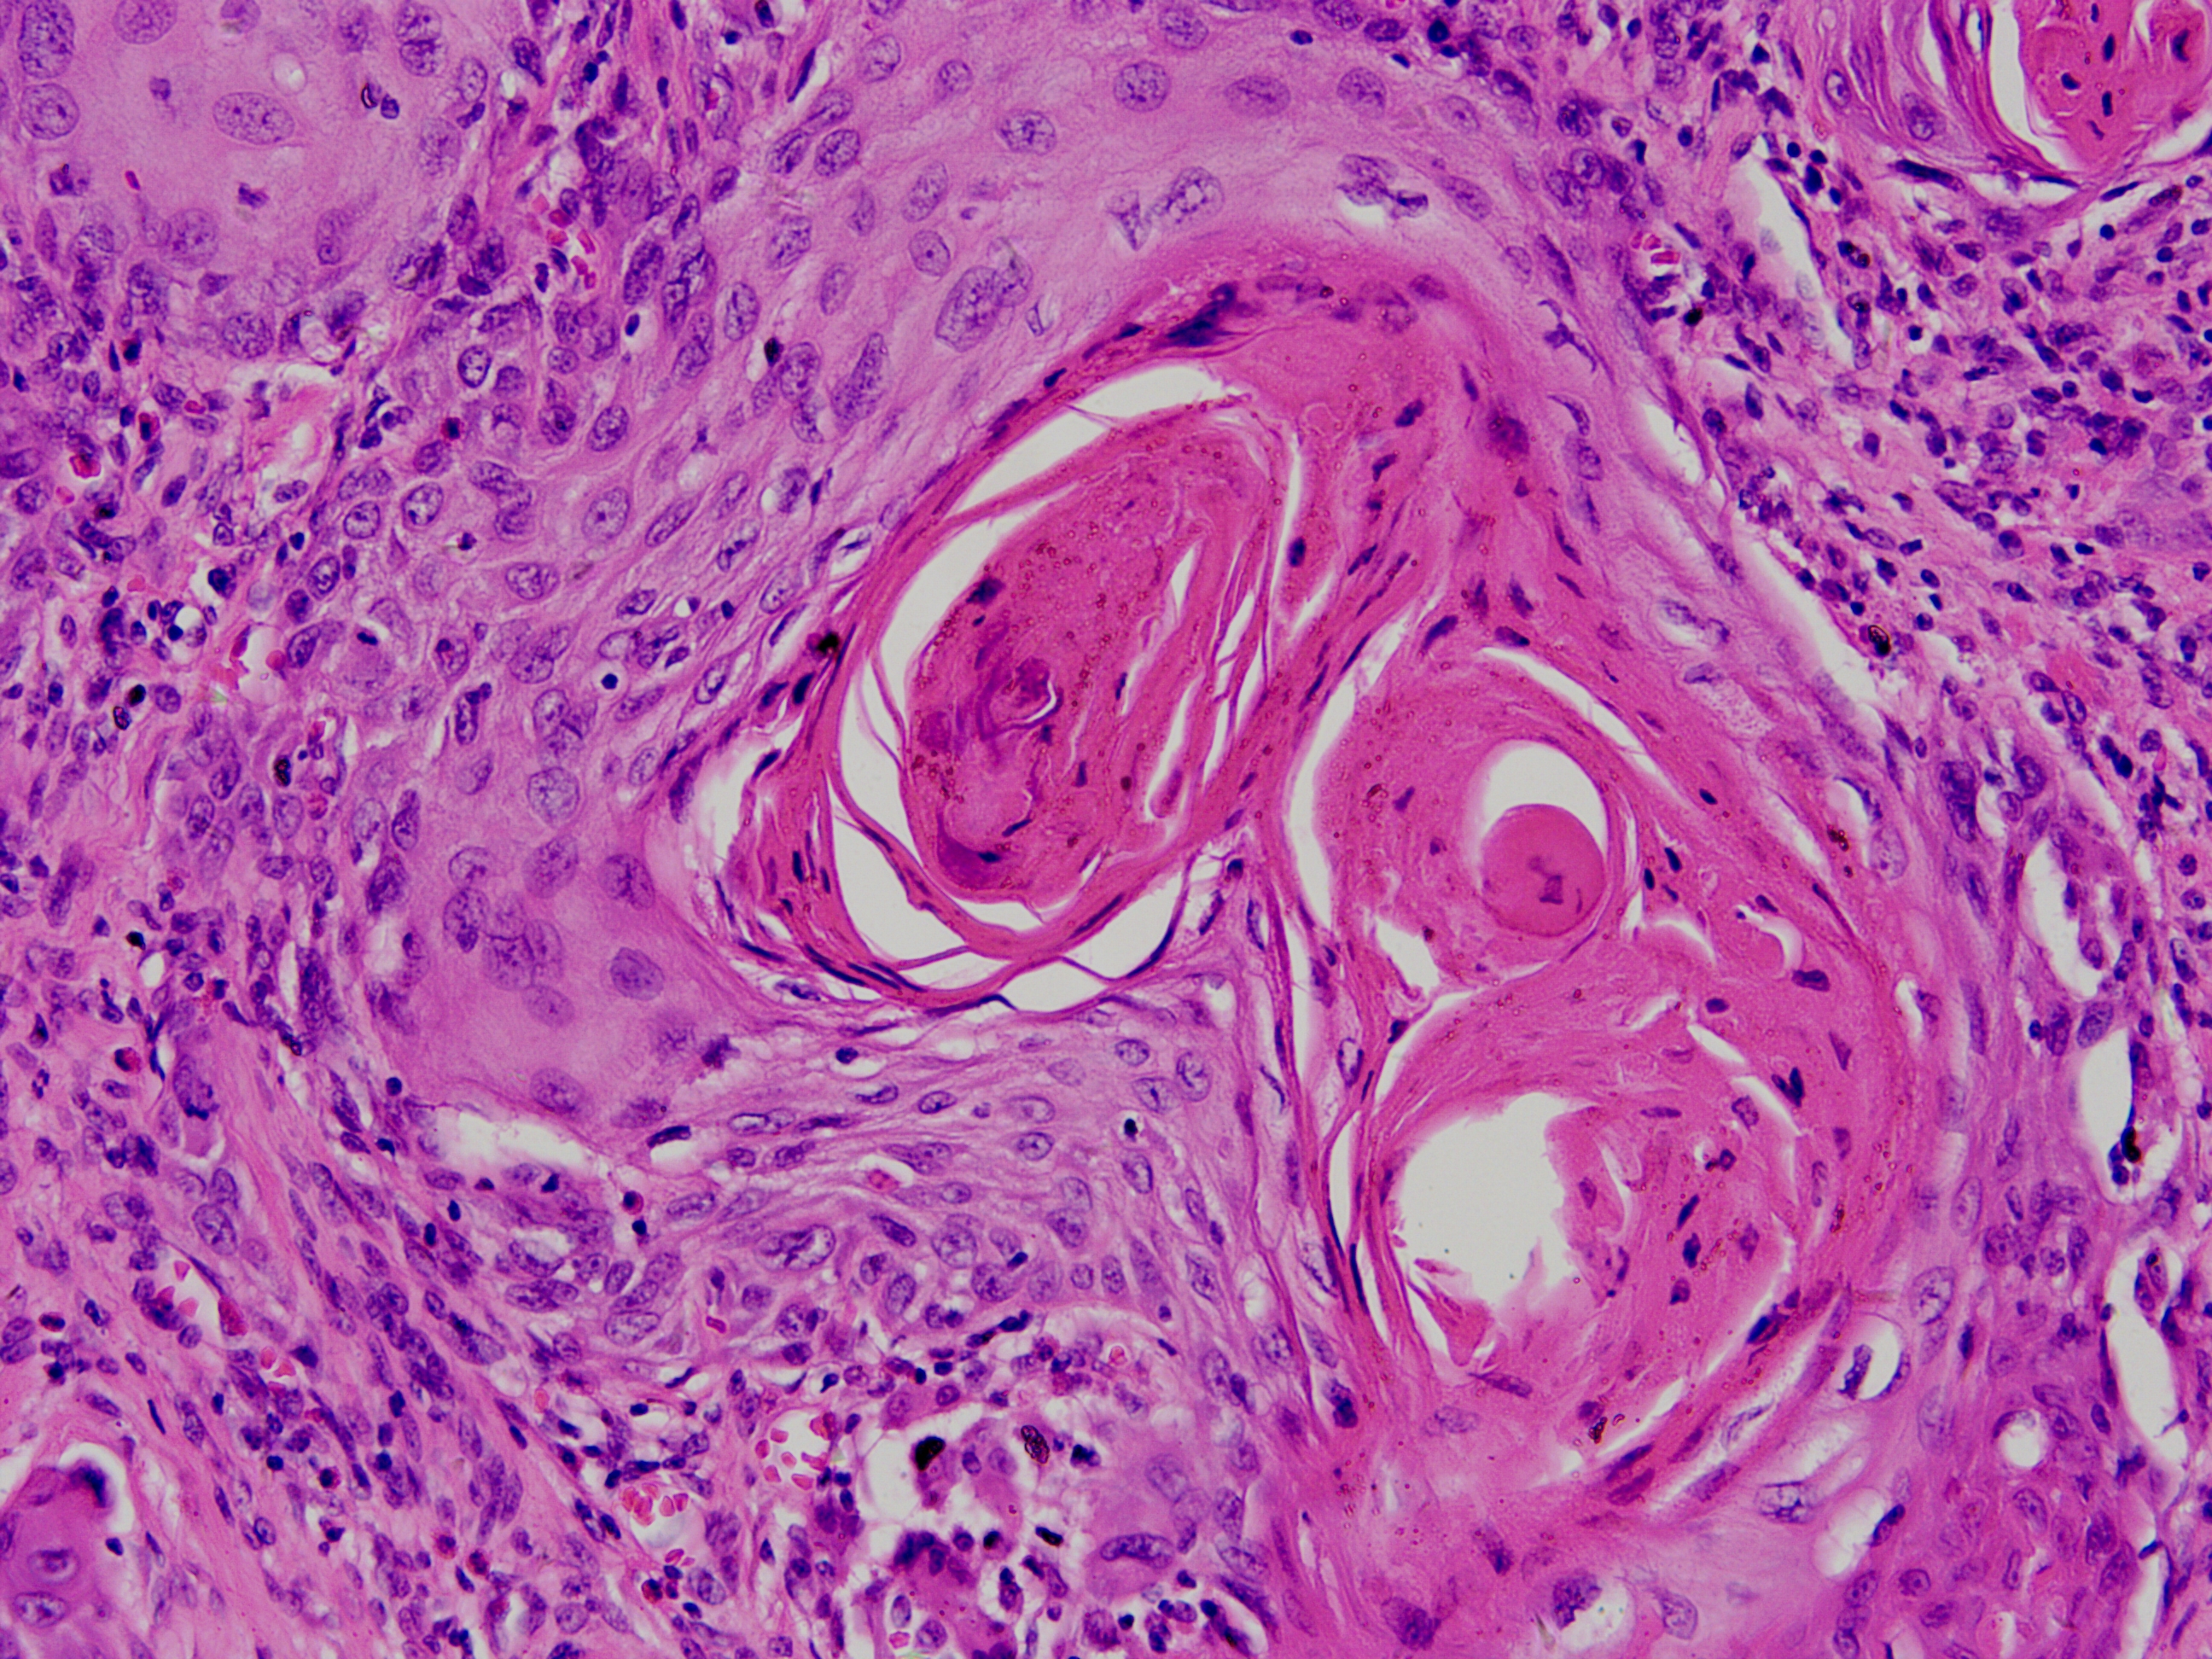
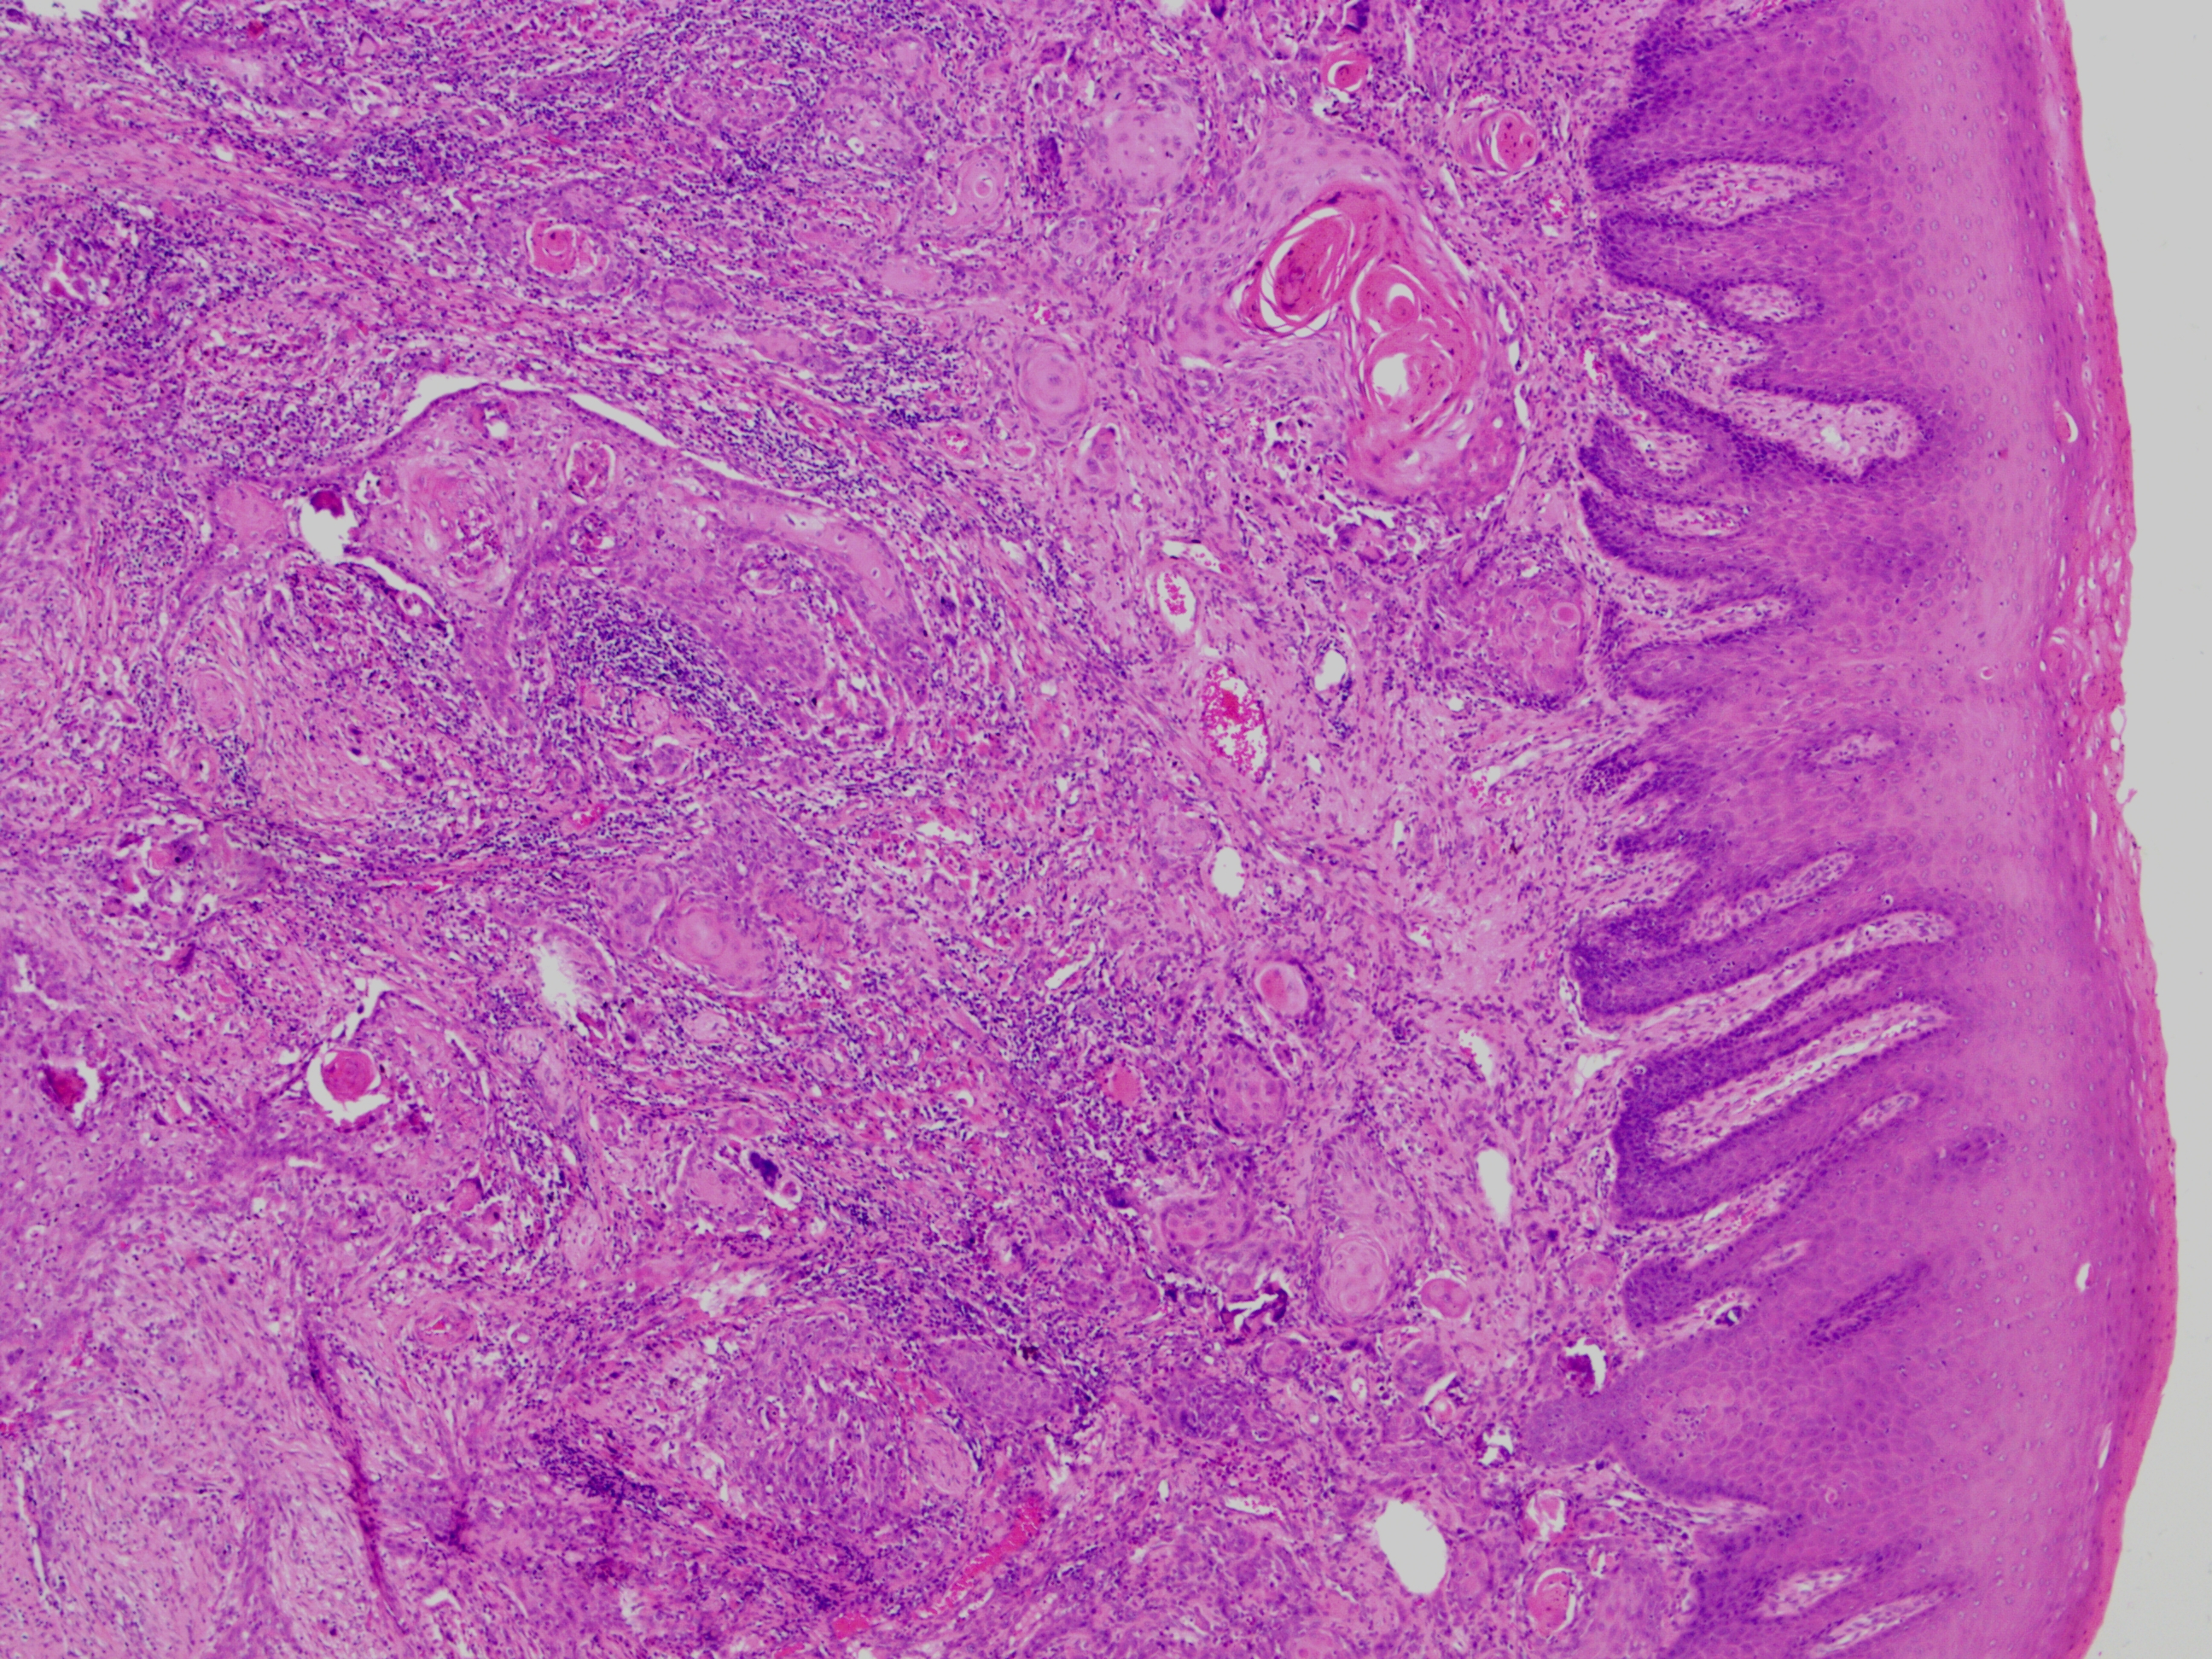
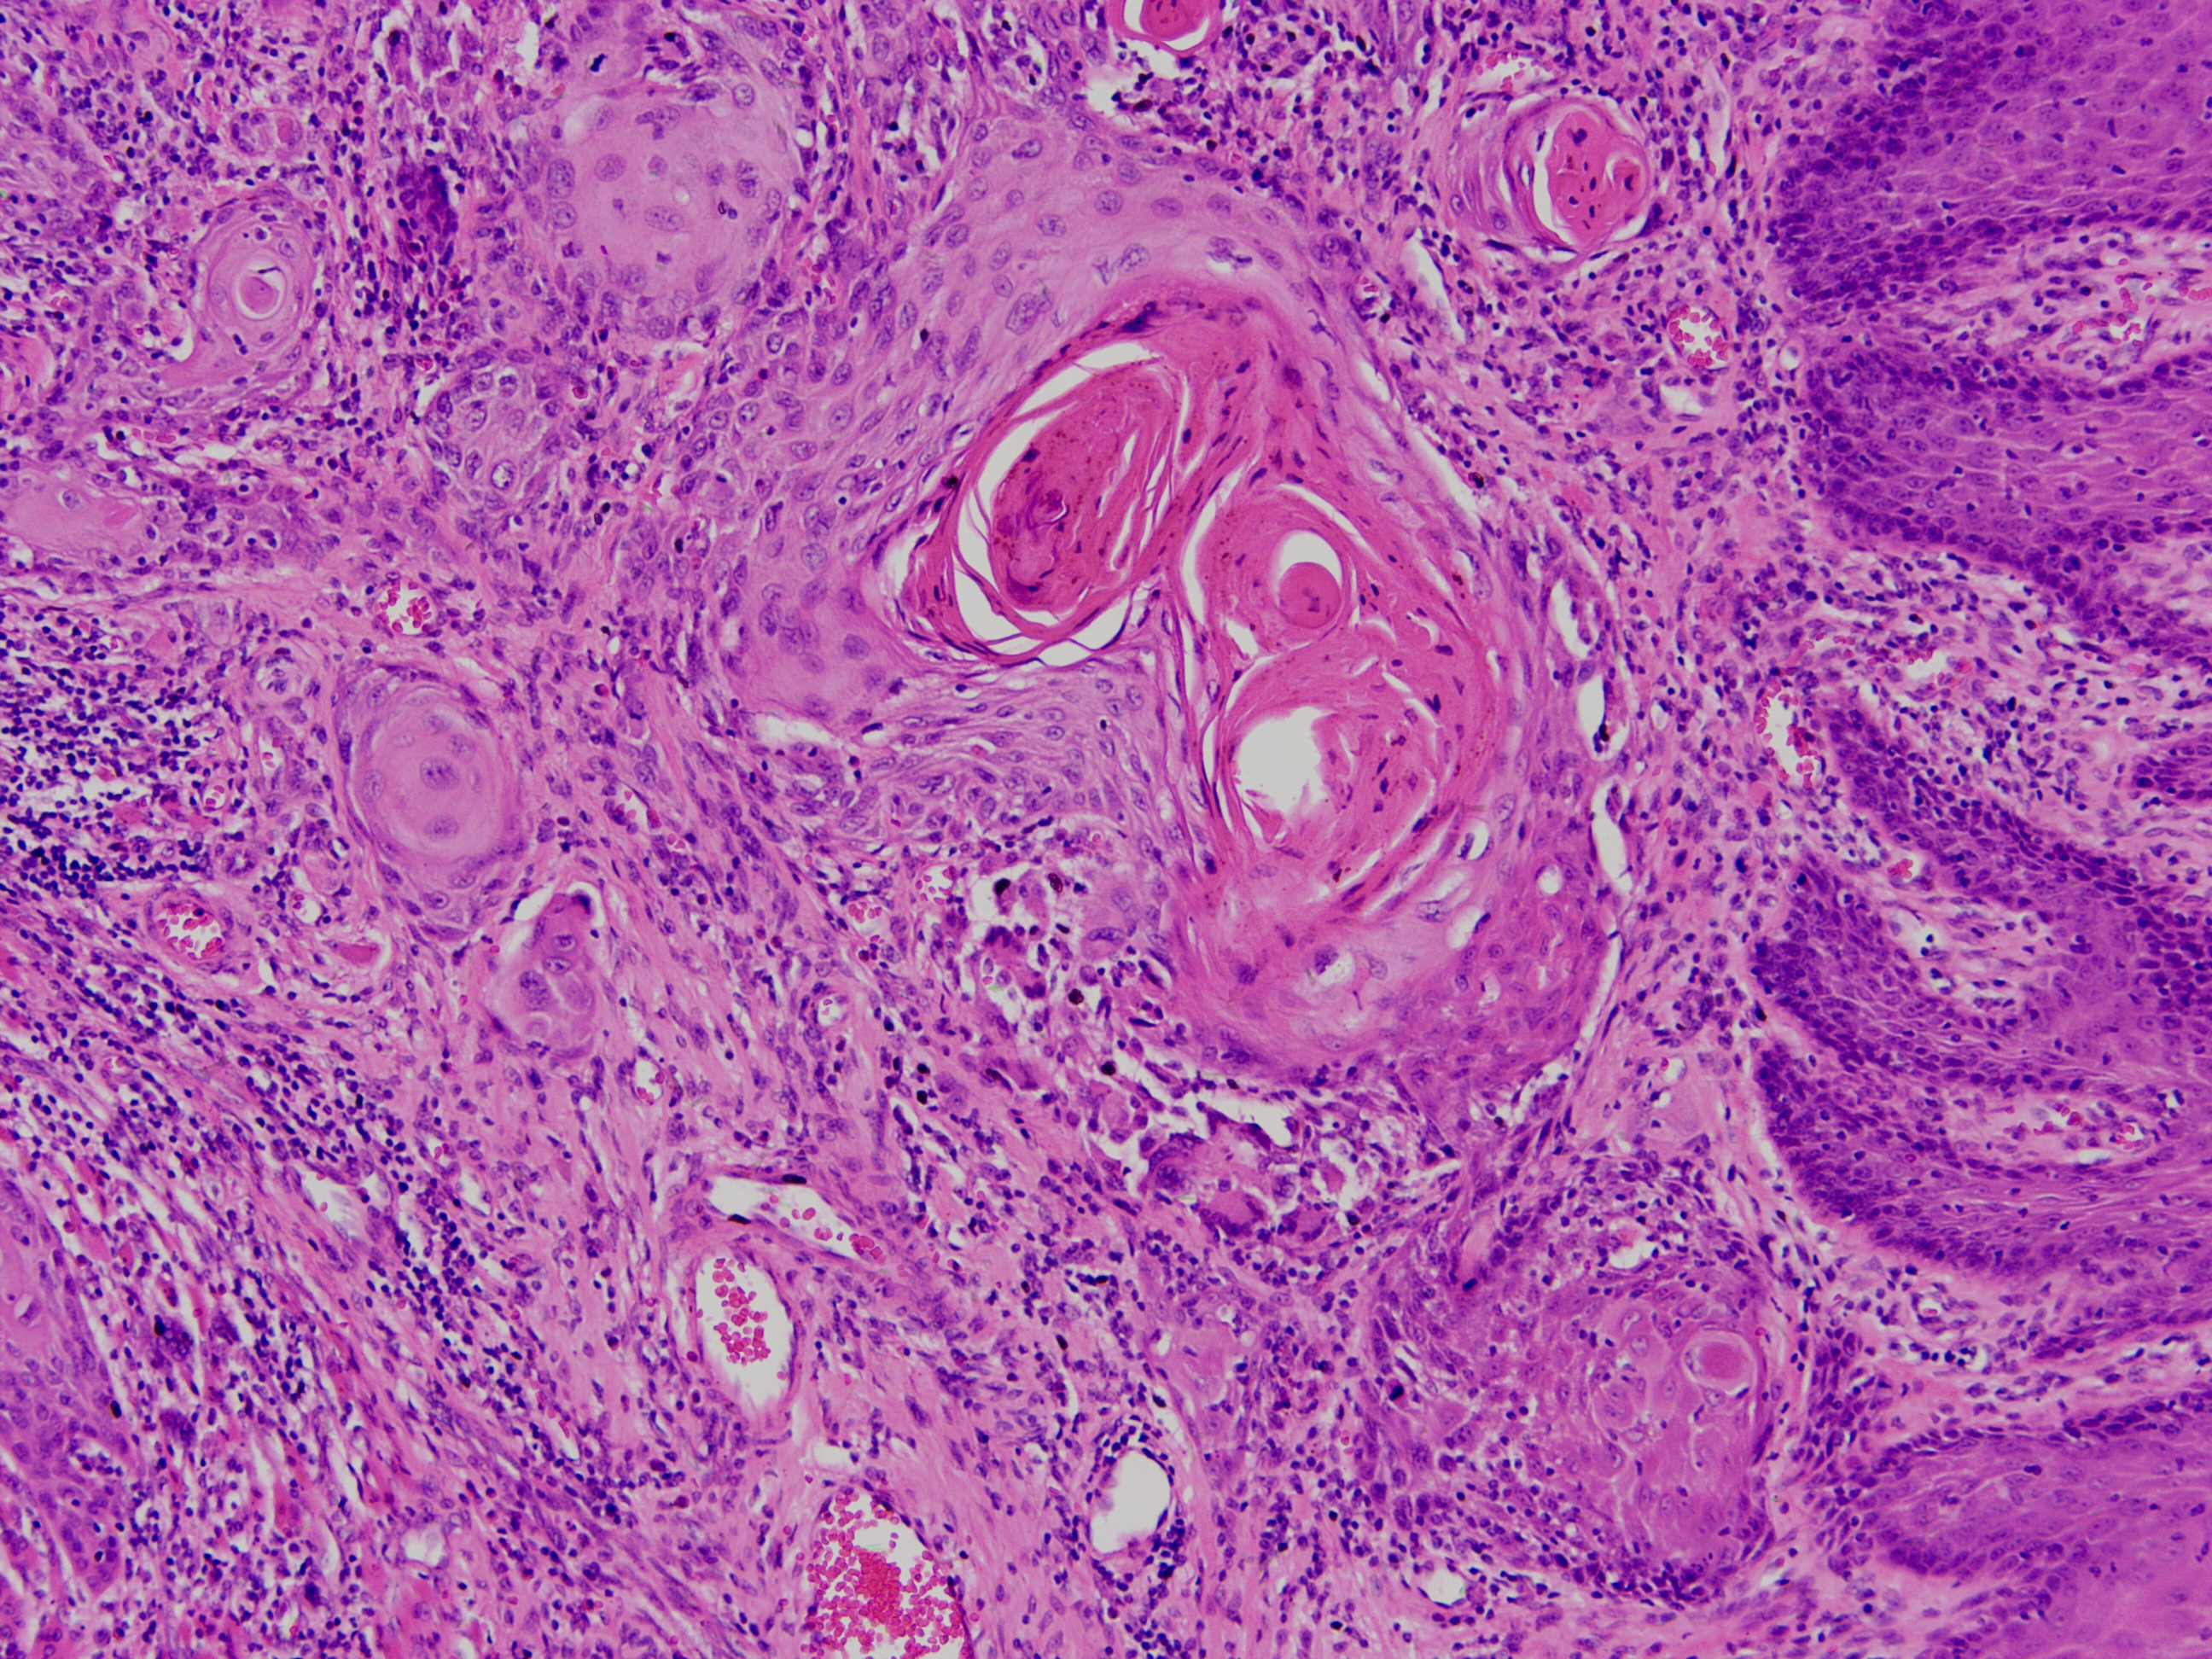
H&E section from the tongue showing the lesion at total magnifications of 200×, 40× and 100×, in that order.
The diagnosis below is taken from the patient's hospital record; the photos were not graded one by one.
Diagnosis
Squamous cell carcinoma, moderately differentiated.